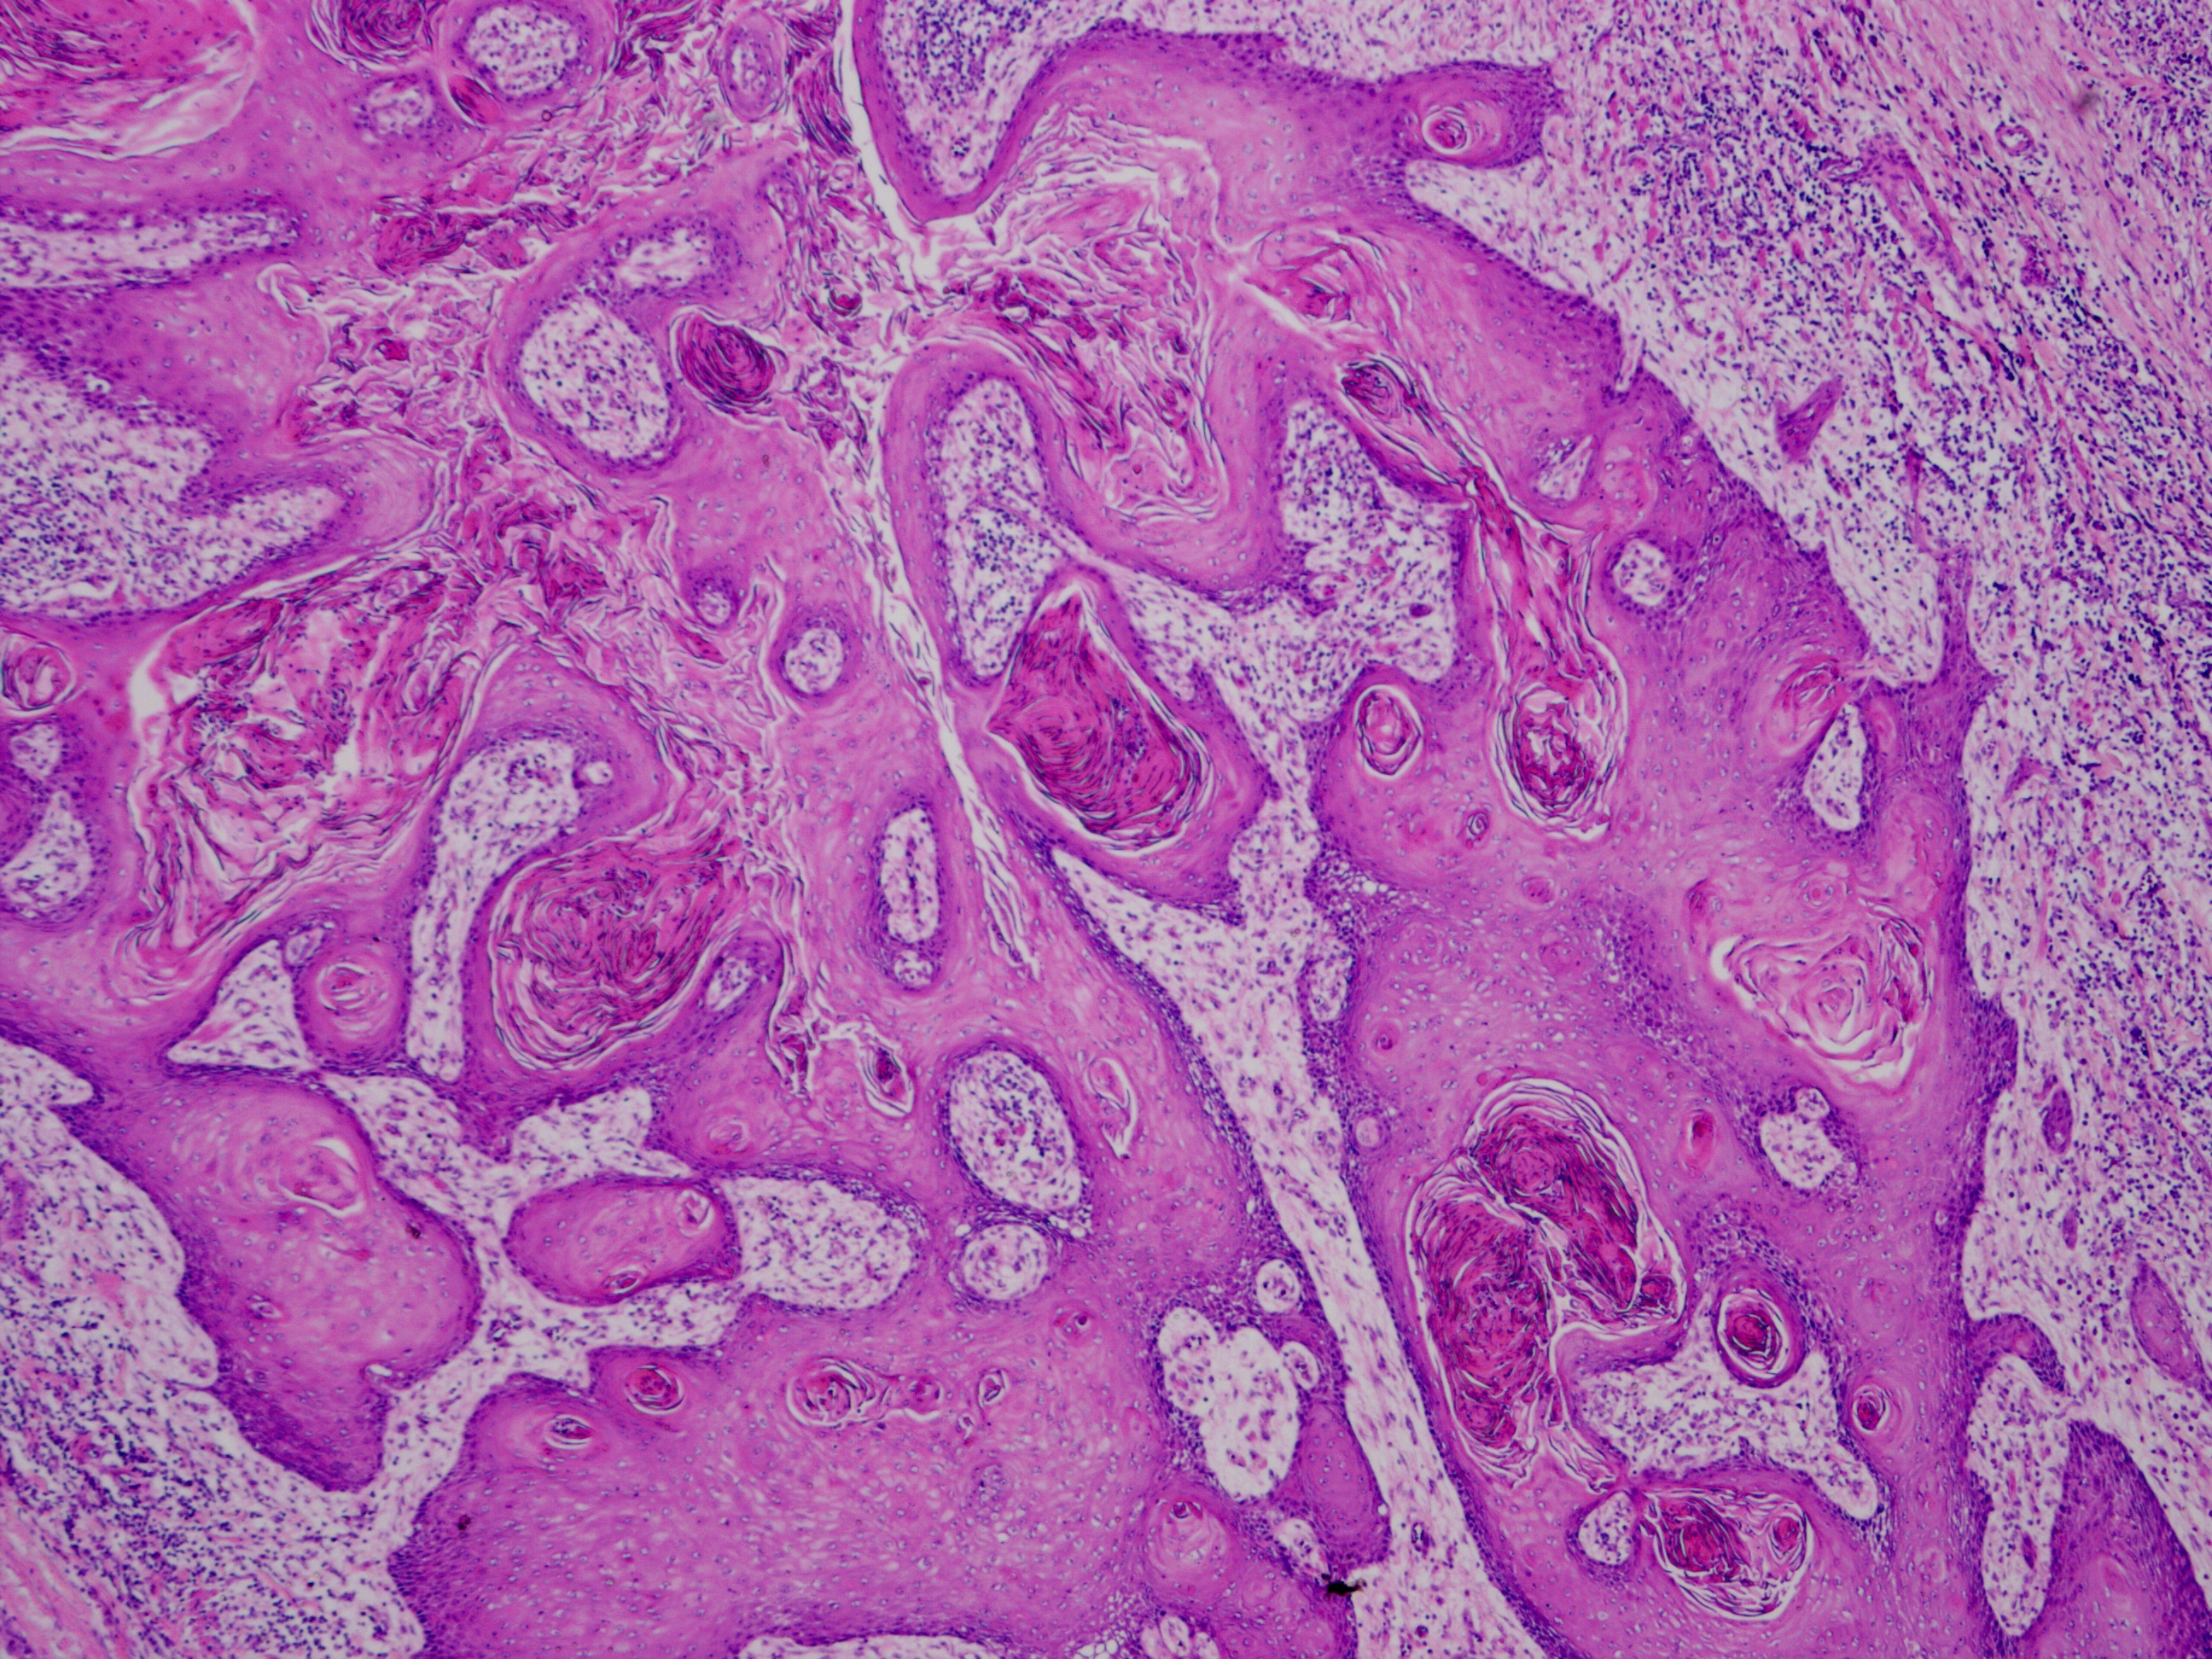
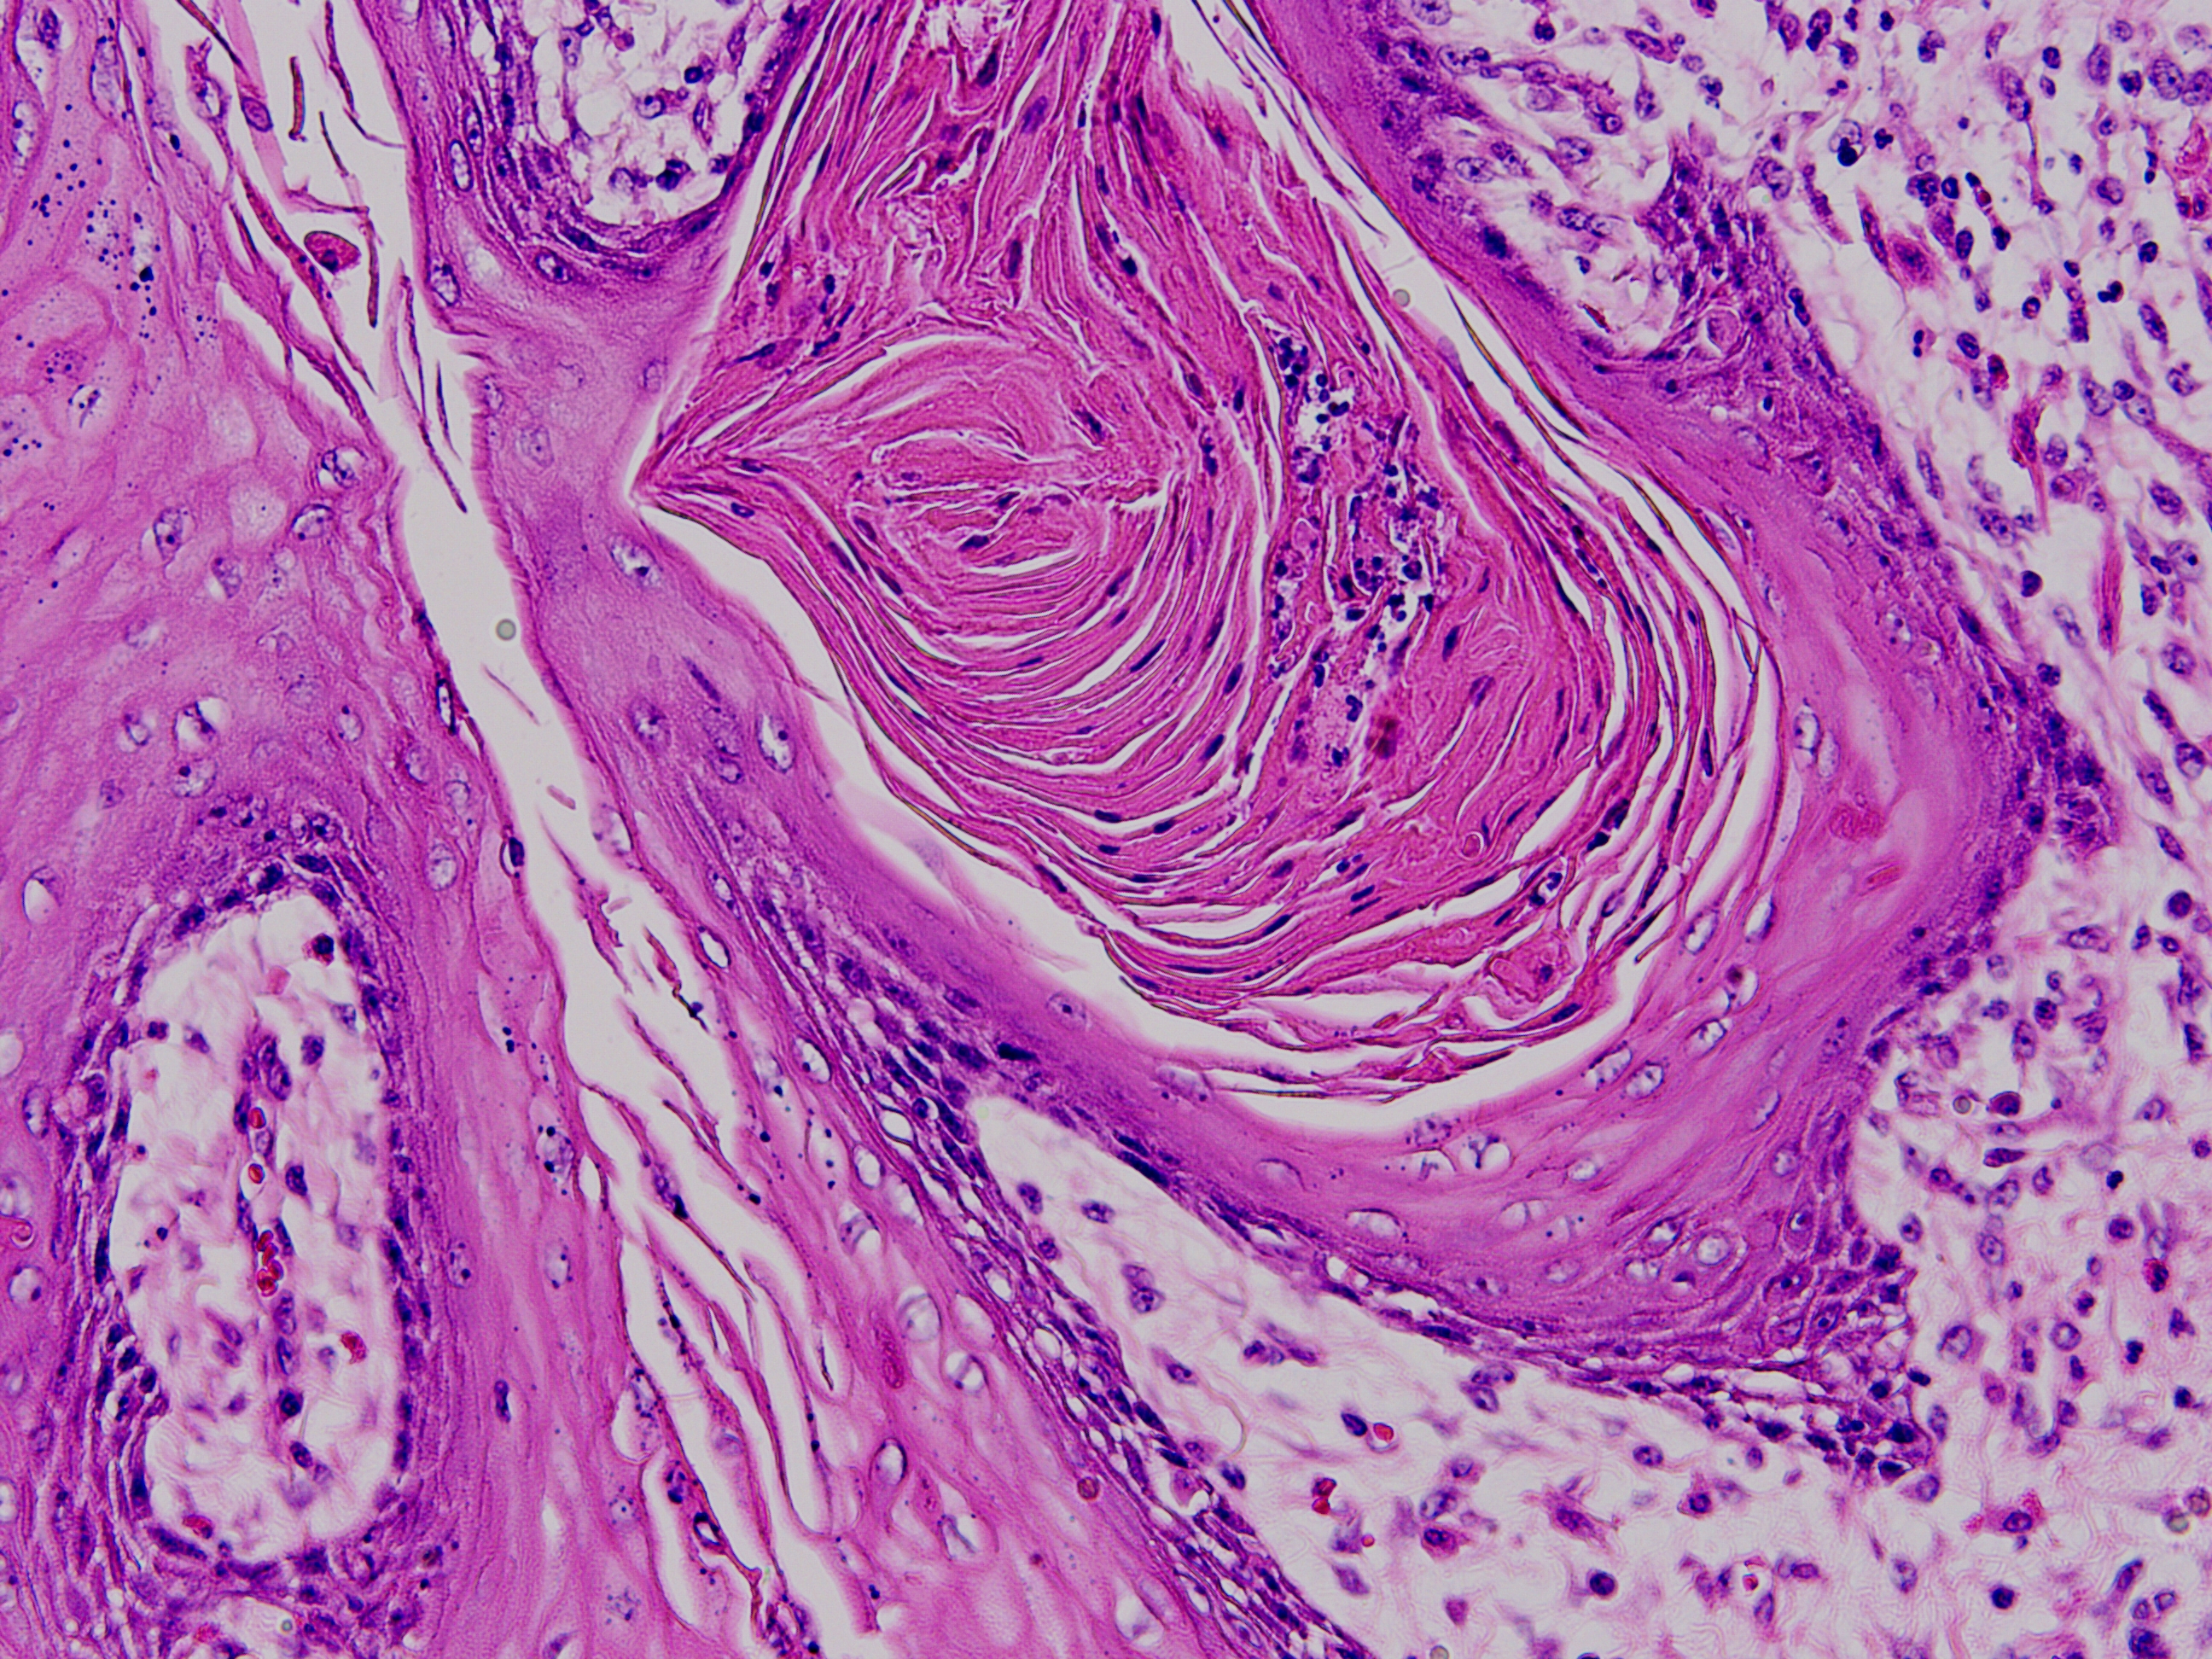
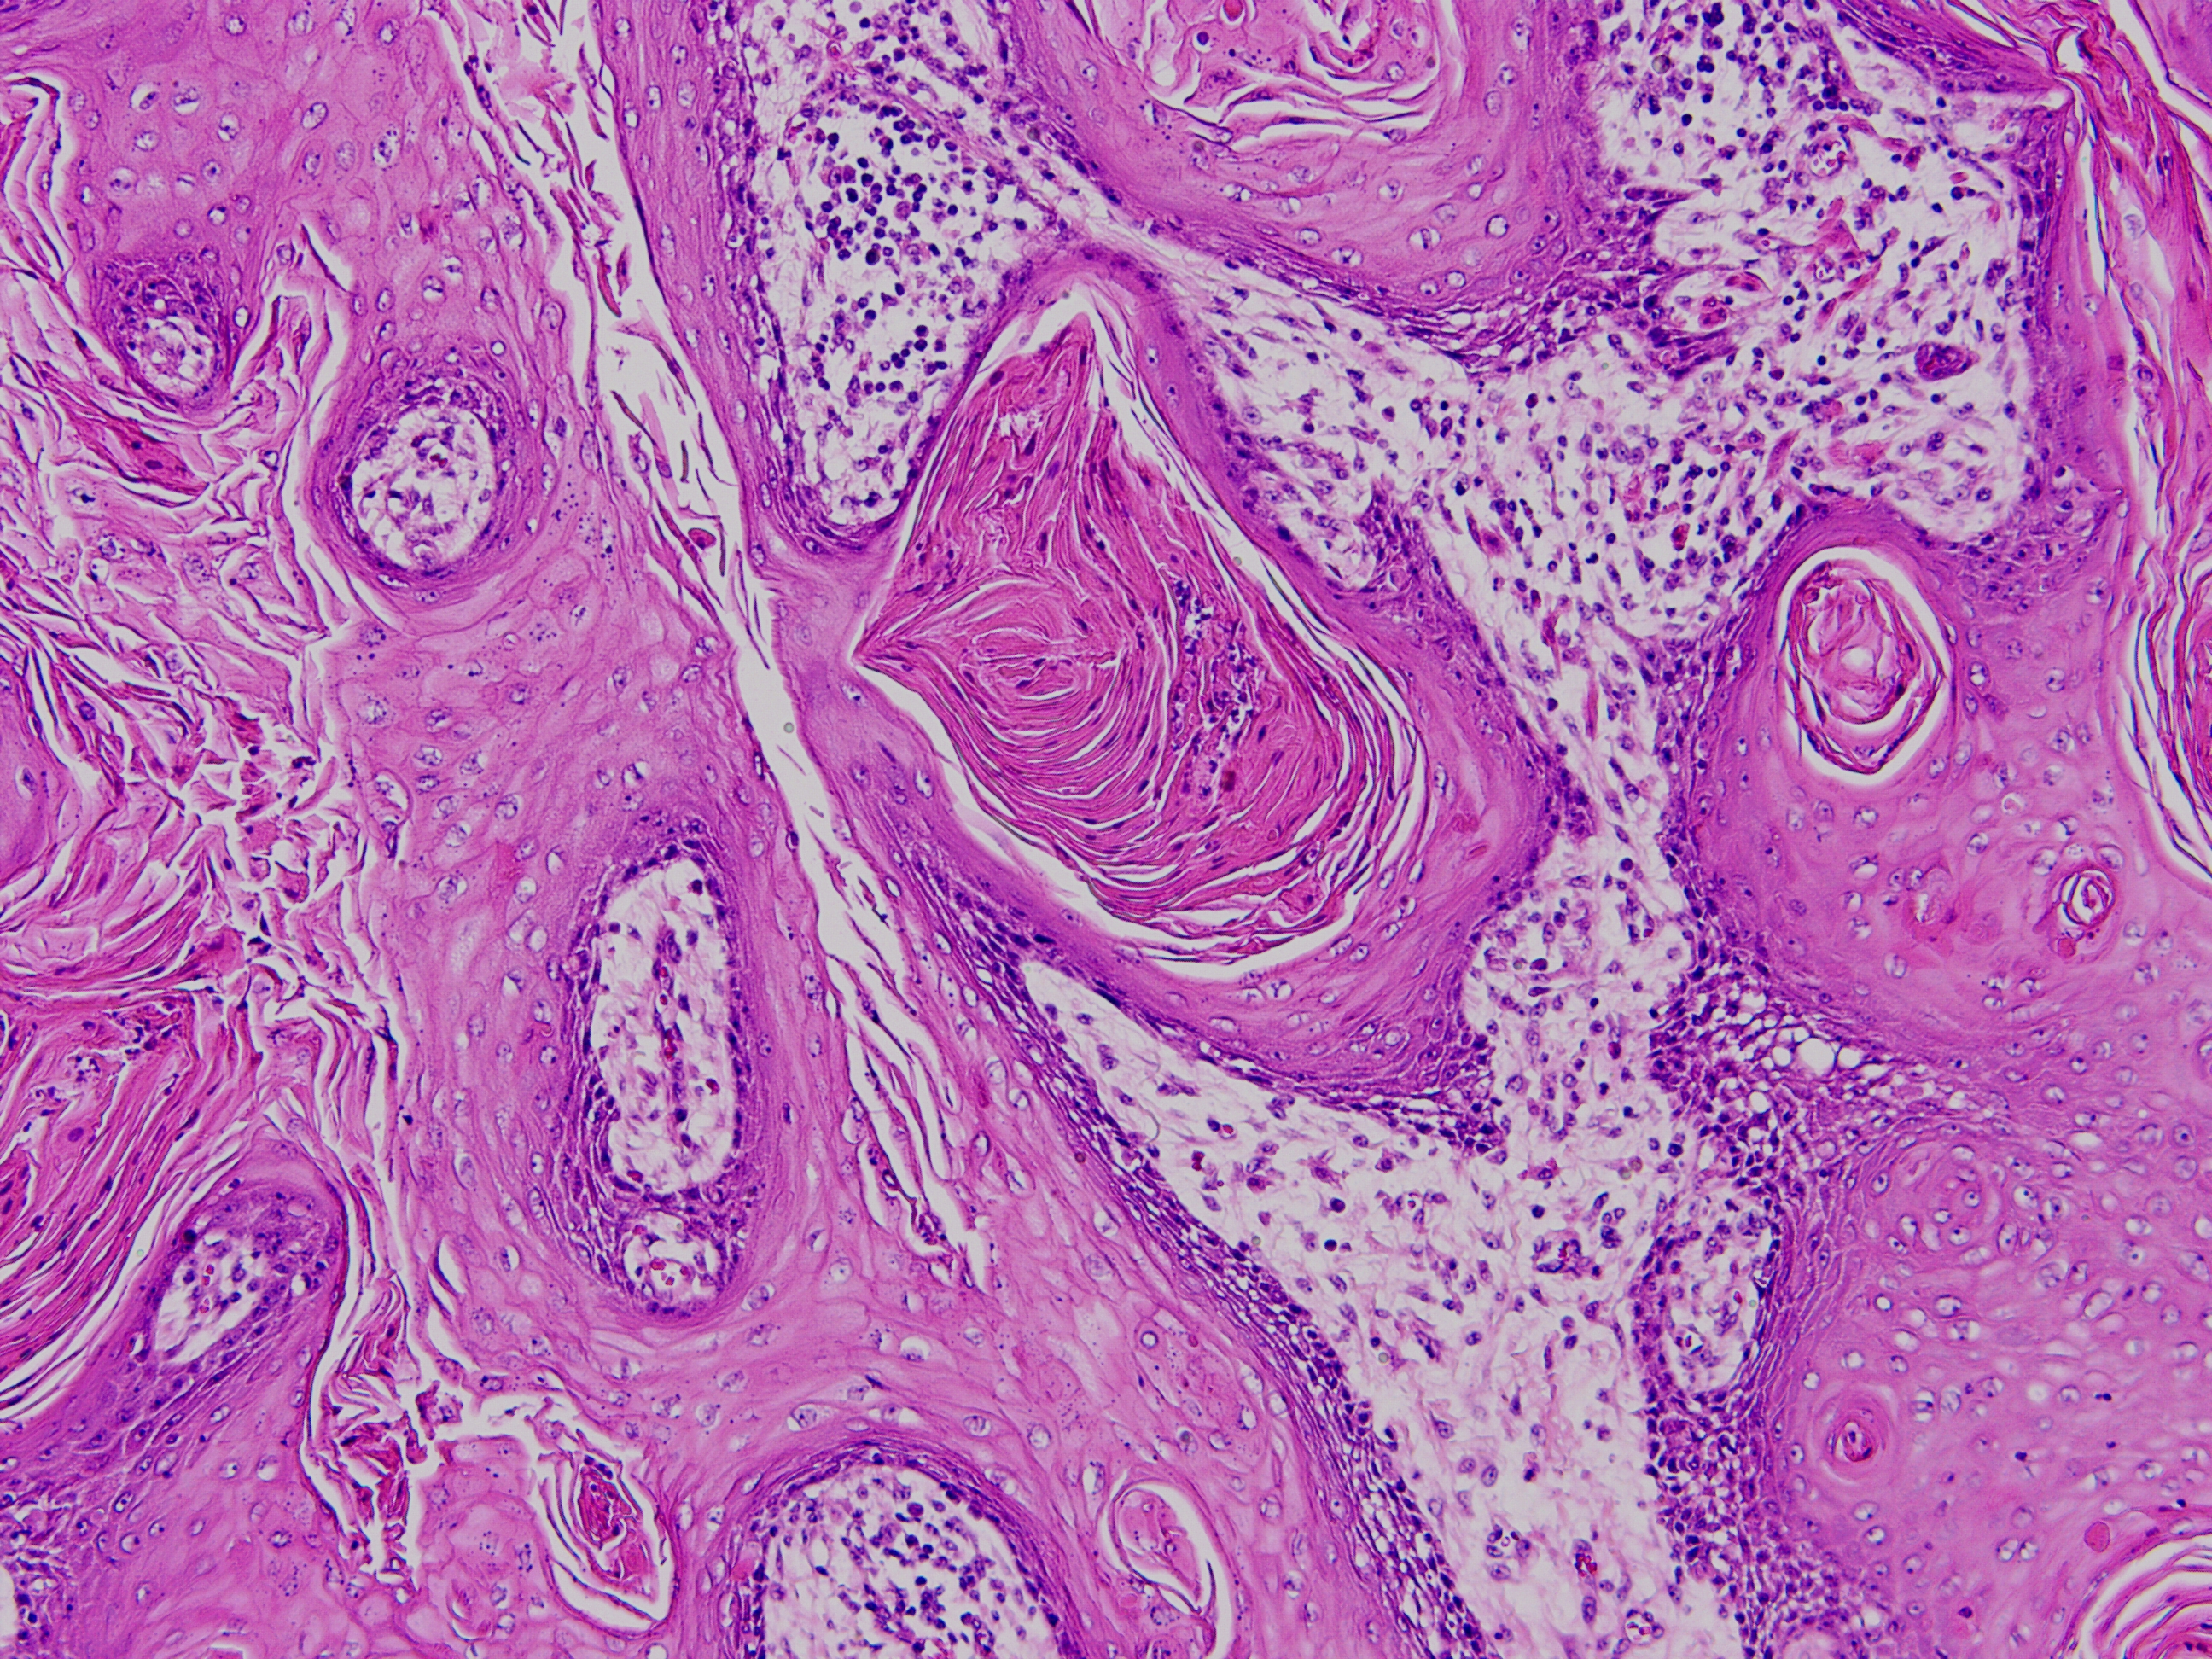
Three microscope photos at total magnifications of 40×, 200× and 100×, in that order: a lesion removed from the inner cheek, stained with H&E, showing the tumor core.
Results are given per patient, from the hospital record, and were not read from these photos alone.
The diagnosis is well differentiated squamous cell carcinoma of the buccal mucosa. There is no record of vascular invasion, perineural invasion (PNI) or regional lymph node metastasis. The surgical margin was clear of tumor.